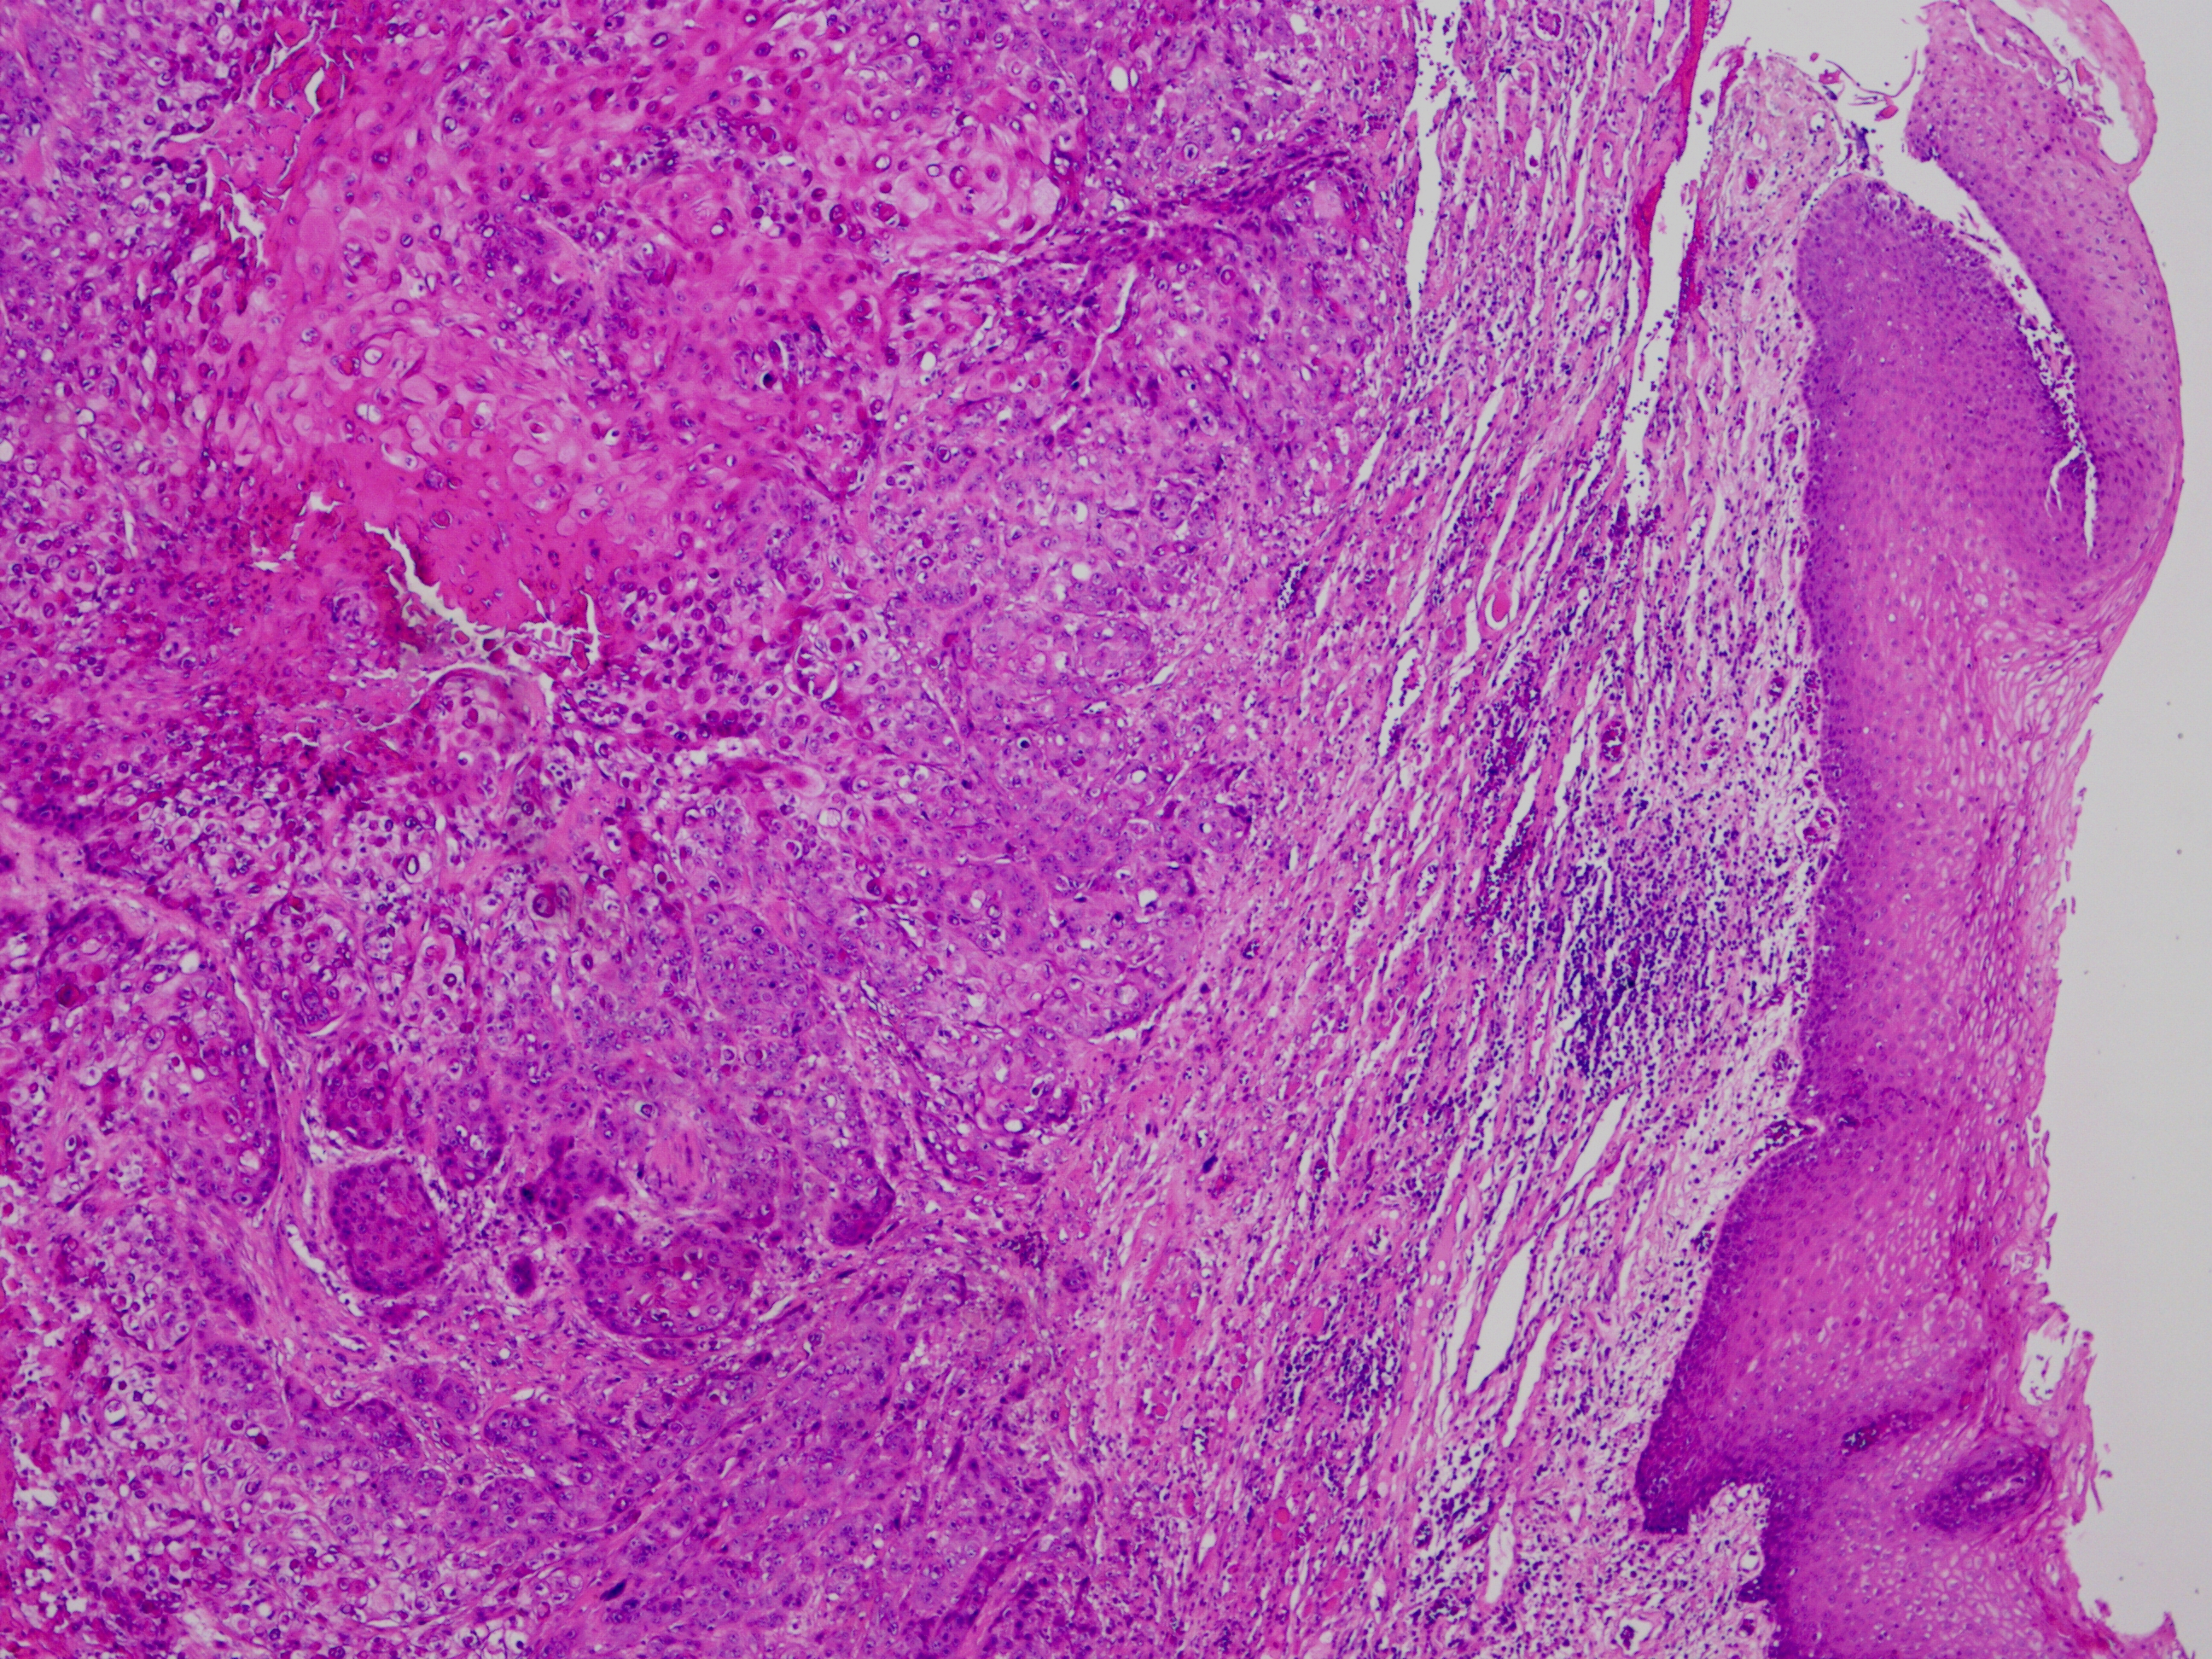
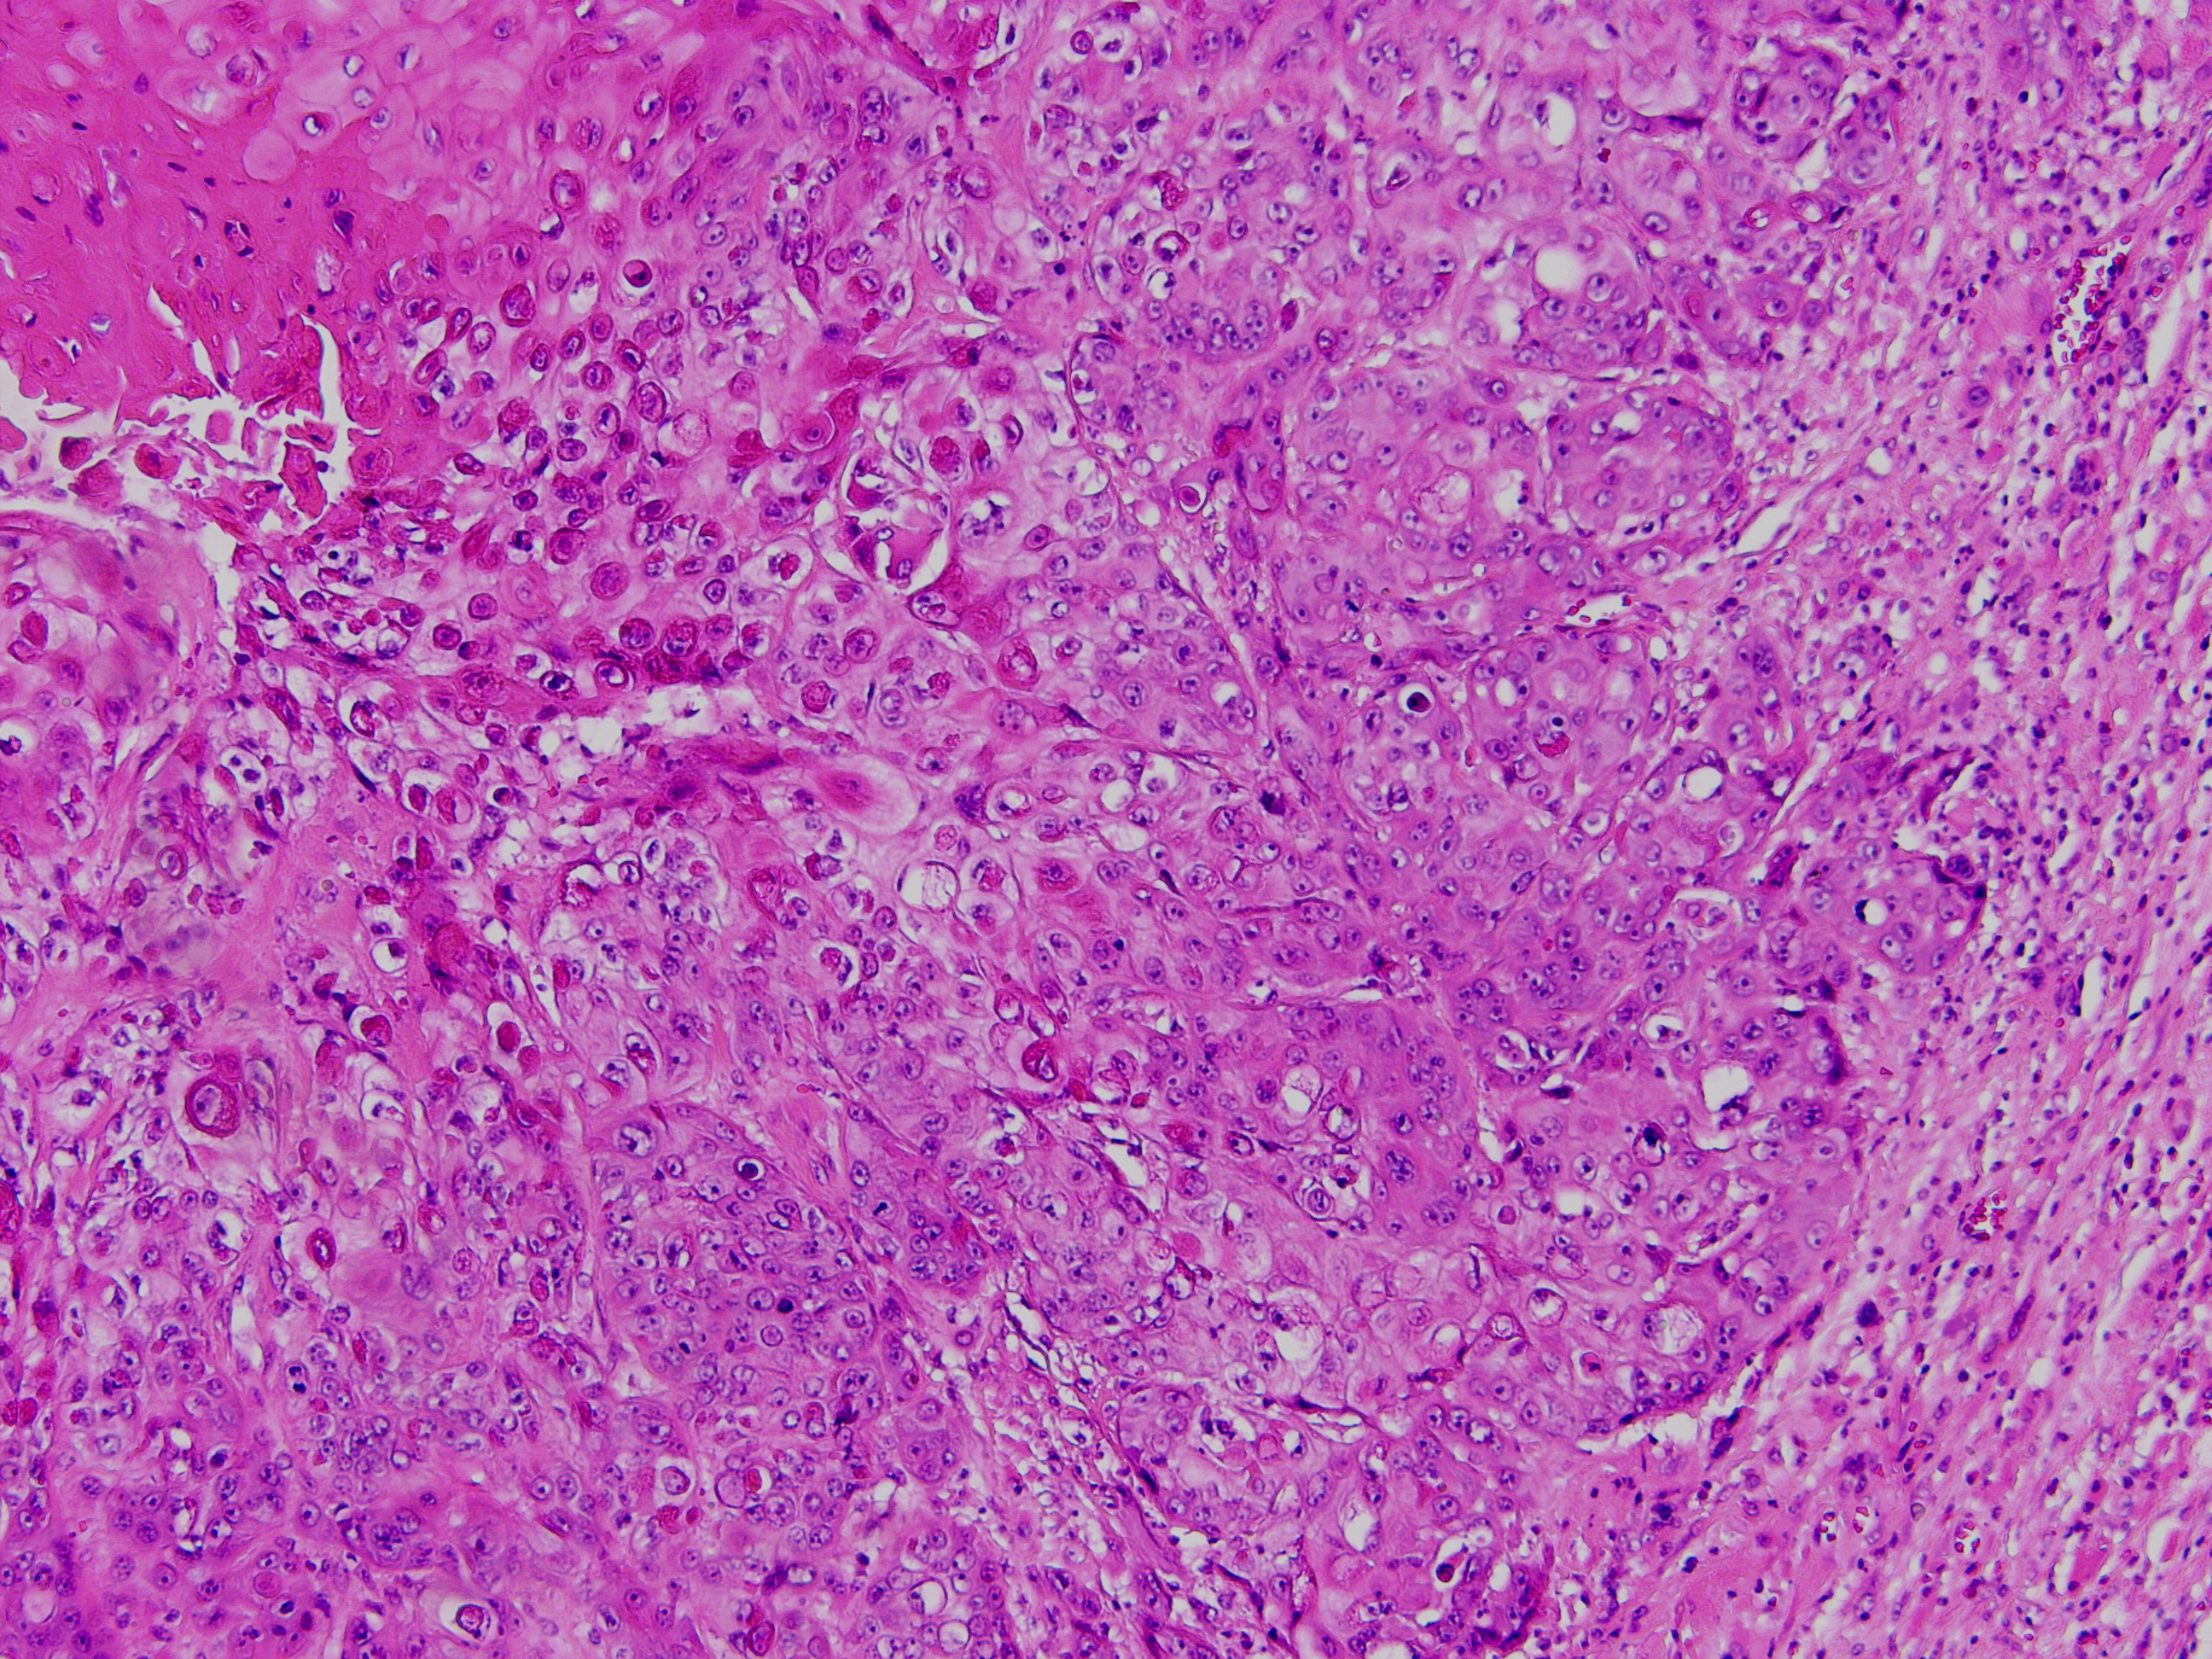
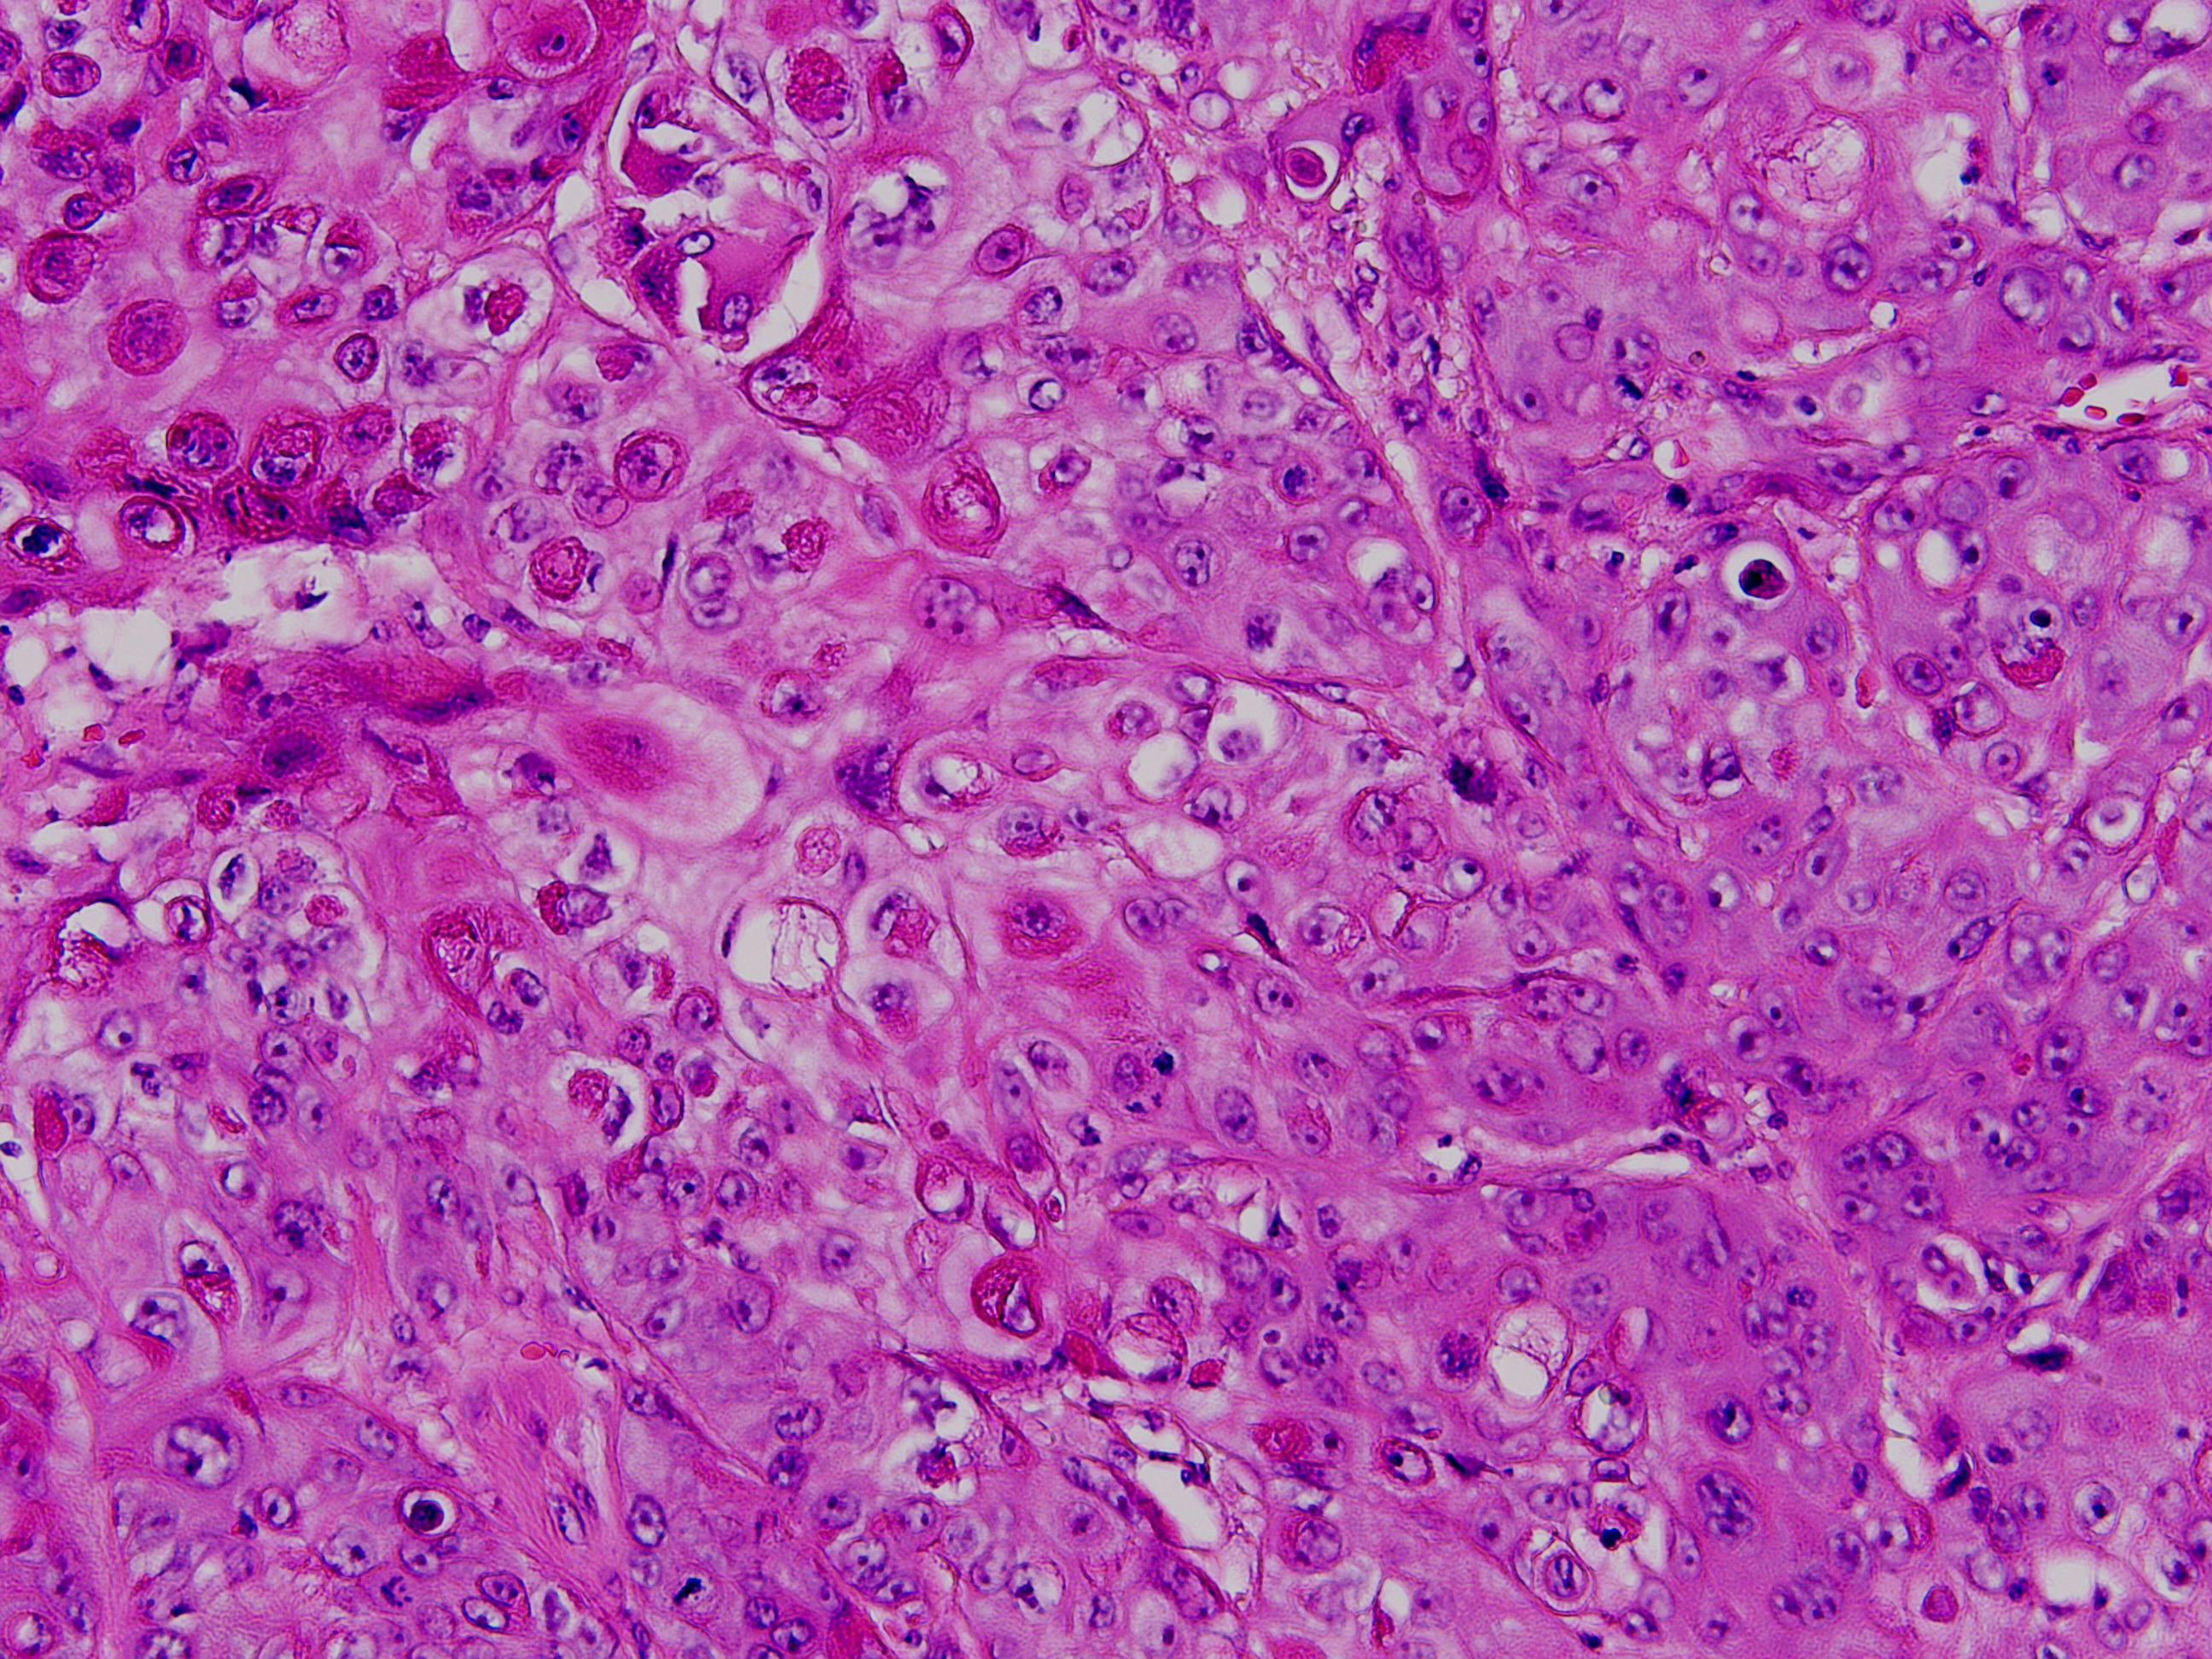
Hematoxylin and eosin section from the tongue, with the tumor photographed through the microscope using 4x, 10x and 20x objectives, in that order.
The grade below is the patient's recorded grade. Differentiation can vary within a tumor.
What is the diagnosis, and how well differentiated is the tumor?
Oral squamous cell carcinoma, moderately differentiated.